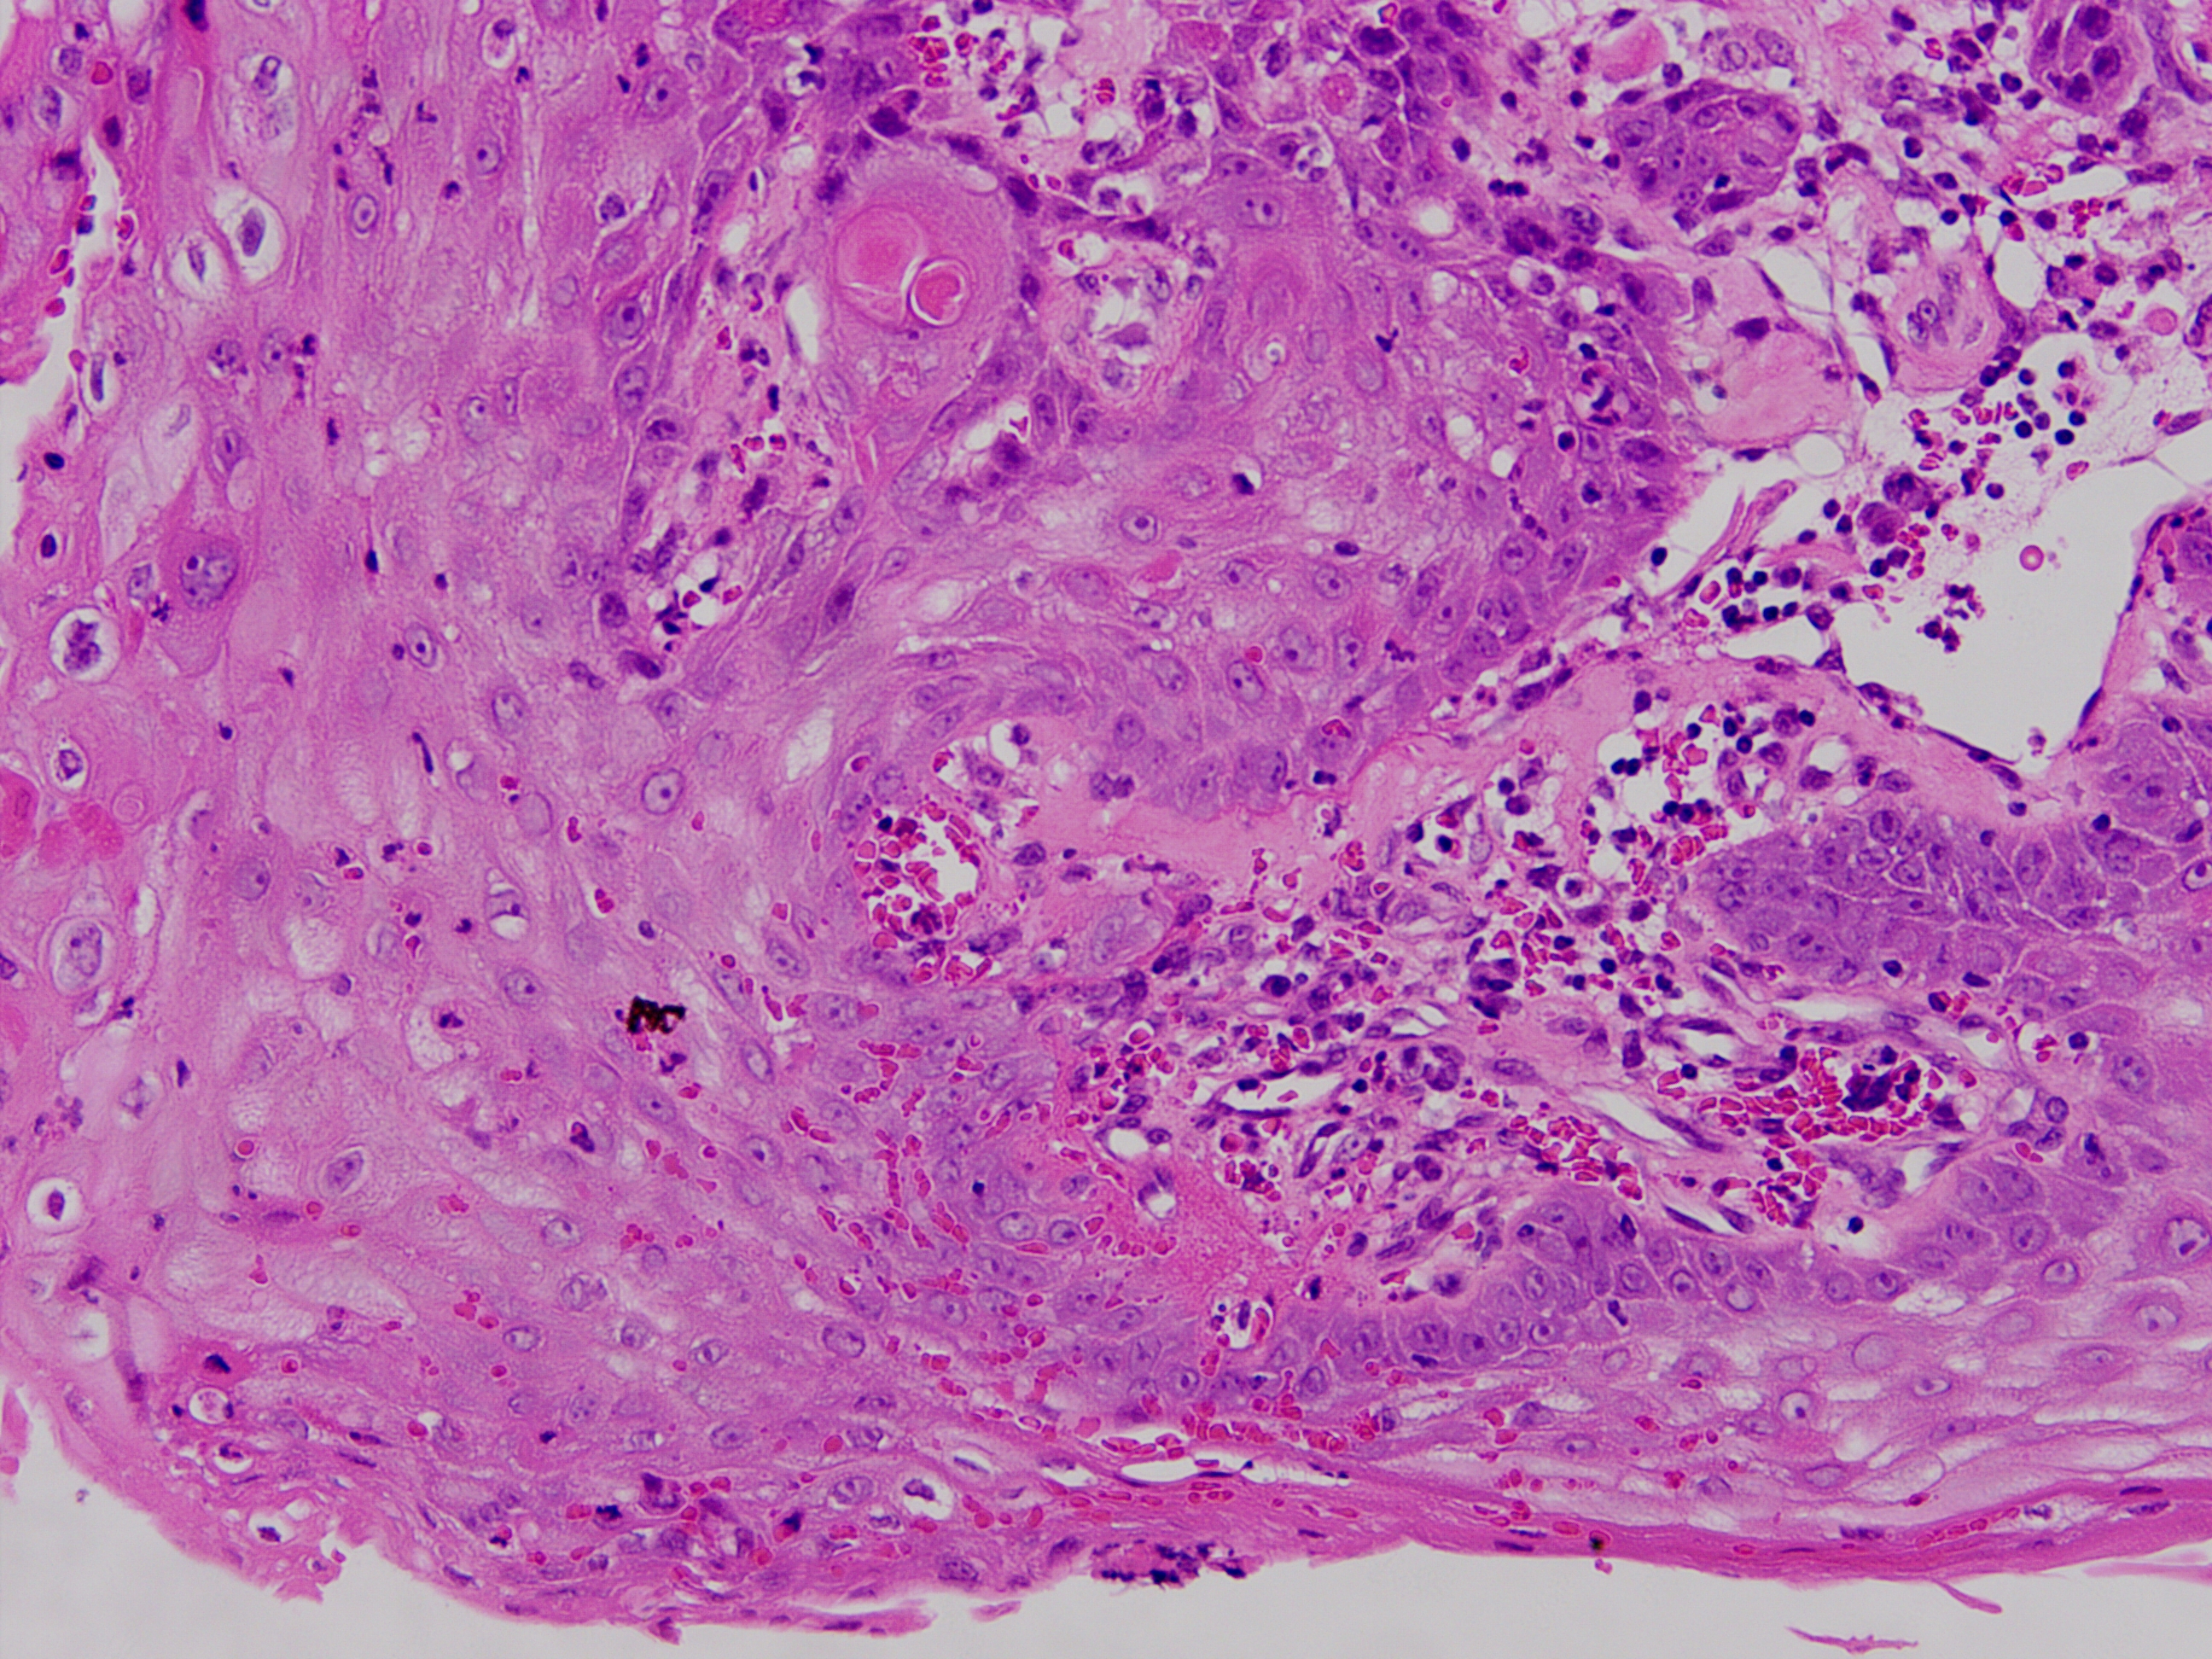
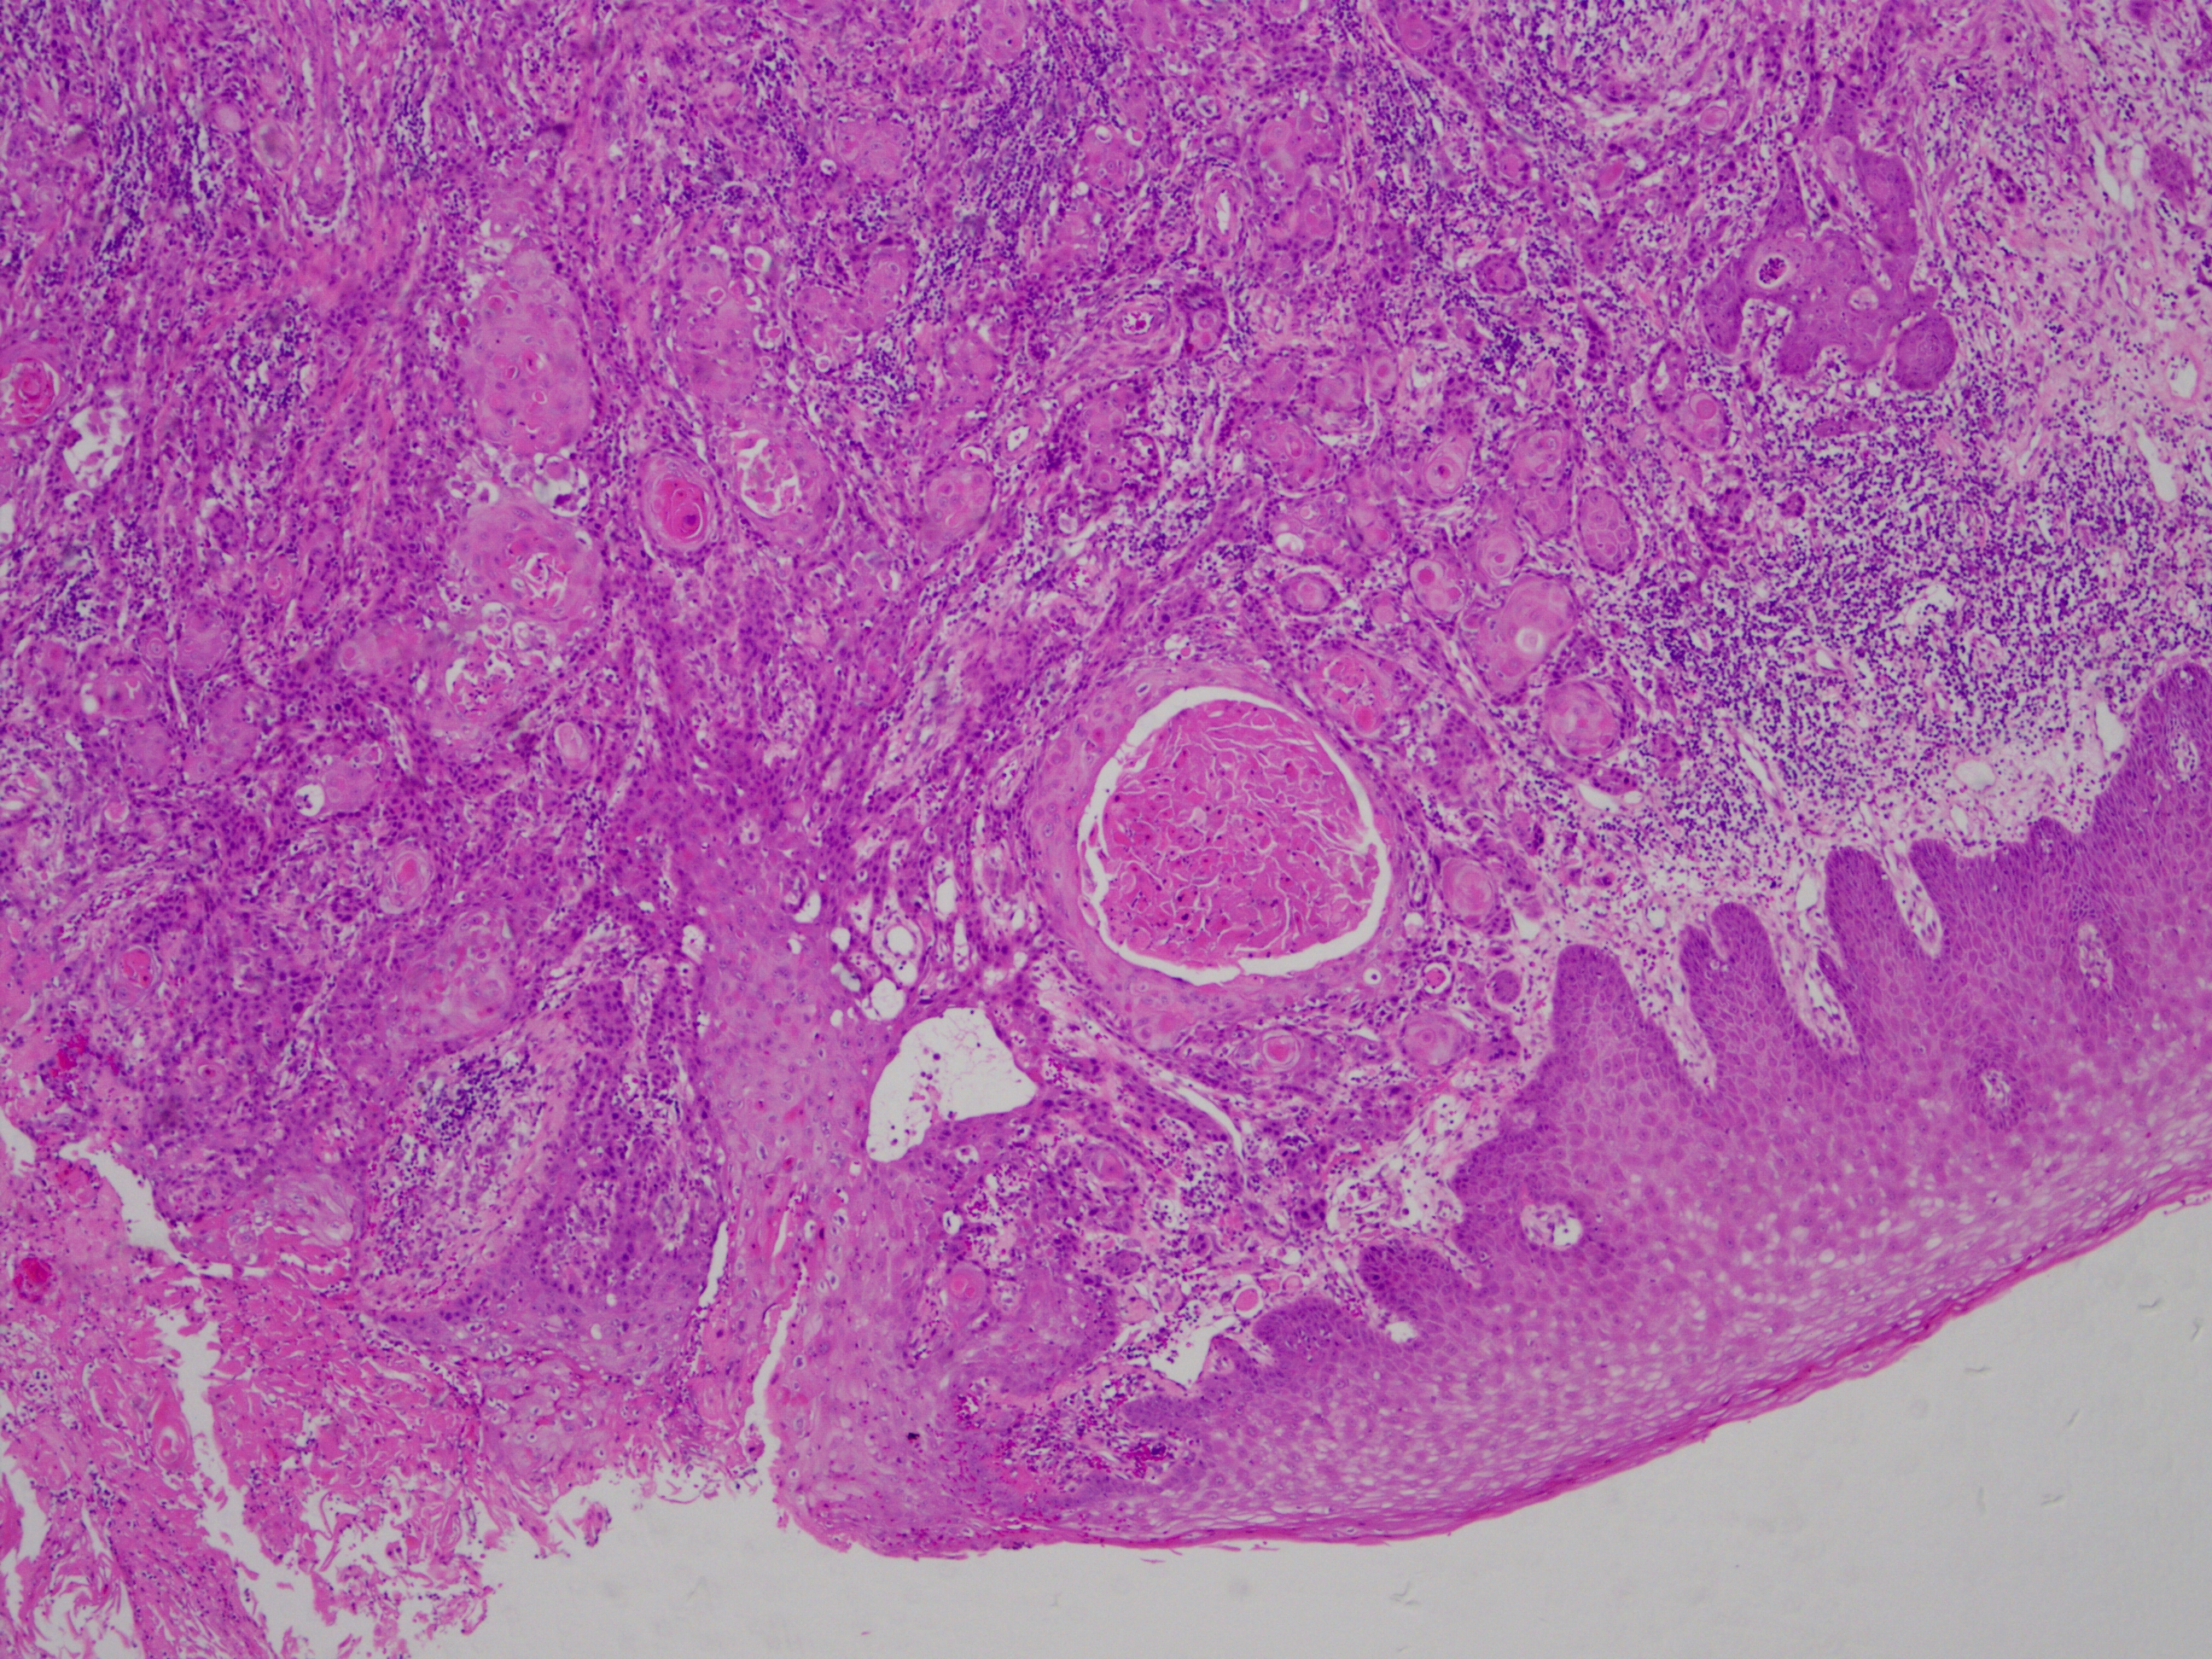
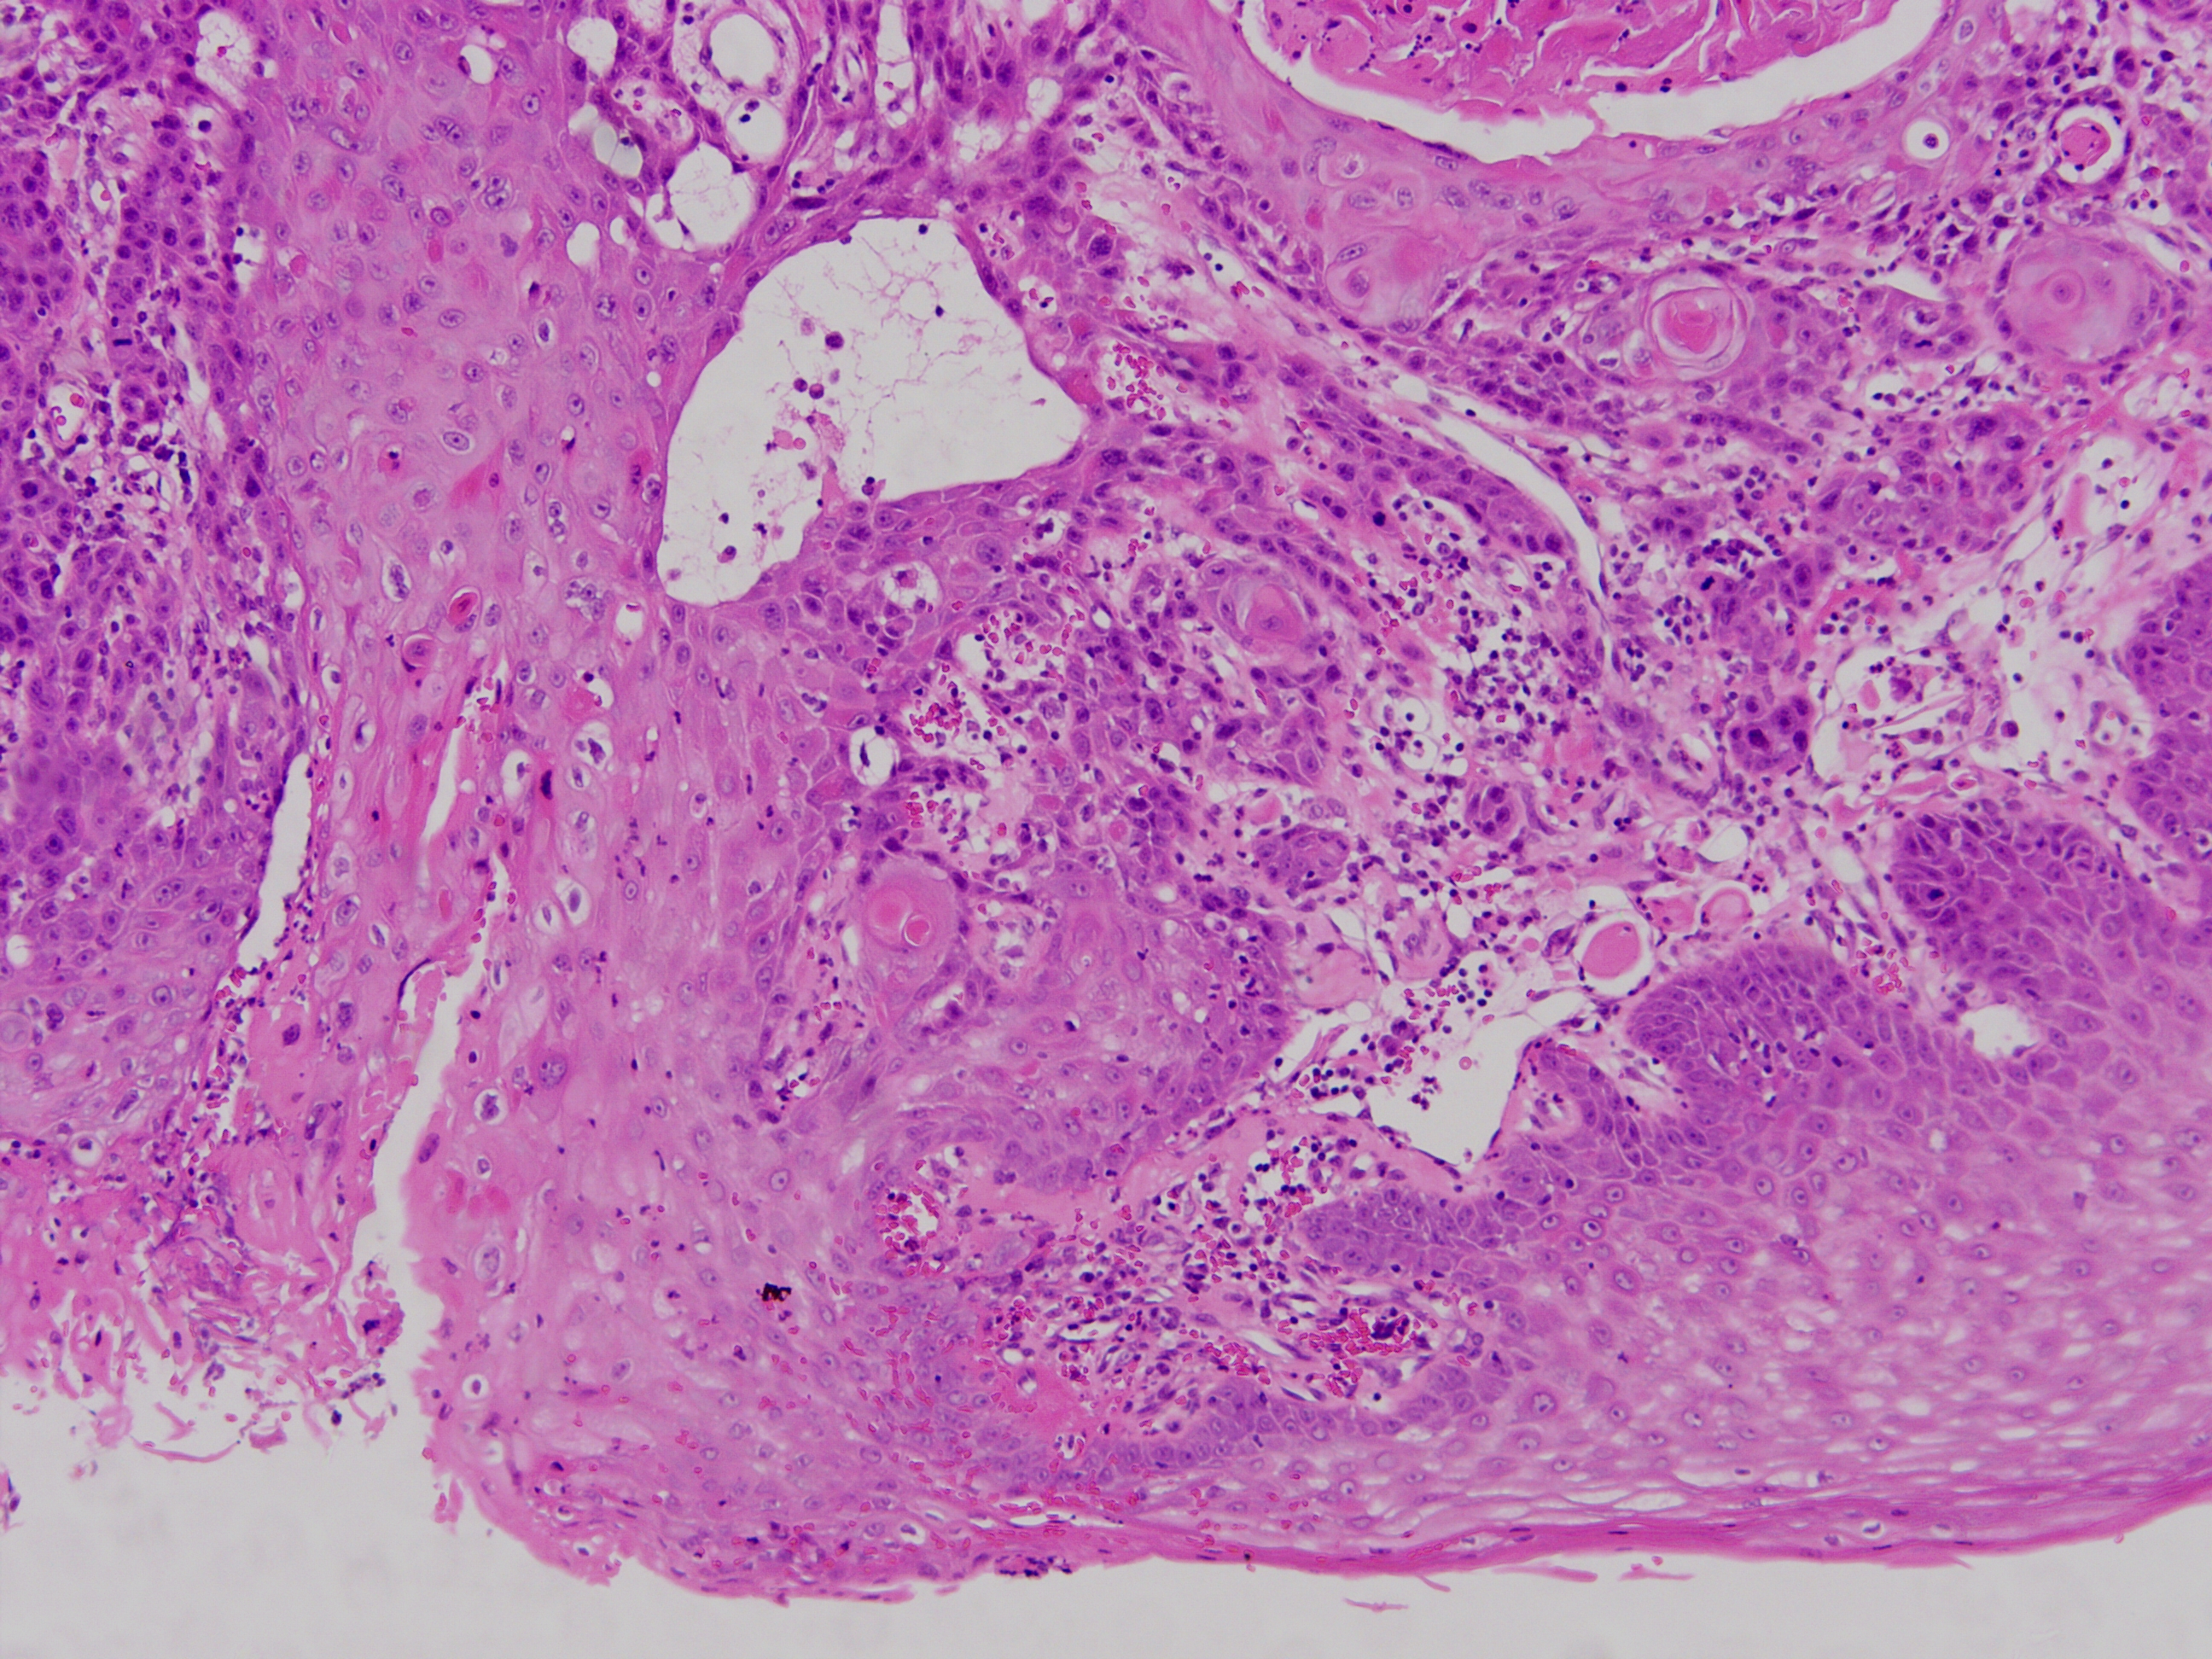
Three microscope photos at total magnifications of 200×, 40× and 100×, in that order: a lesion removed from the tongue, stained with H&E, showing the lesion.
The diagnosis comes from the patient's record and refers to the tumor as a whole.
Pathology gave a diagnosis of oral squamous cell carcinoma.